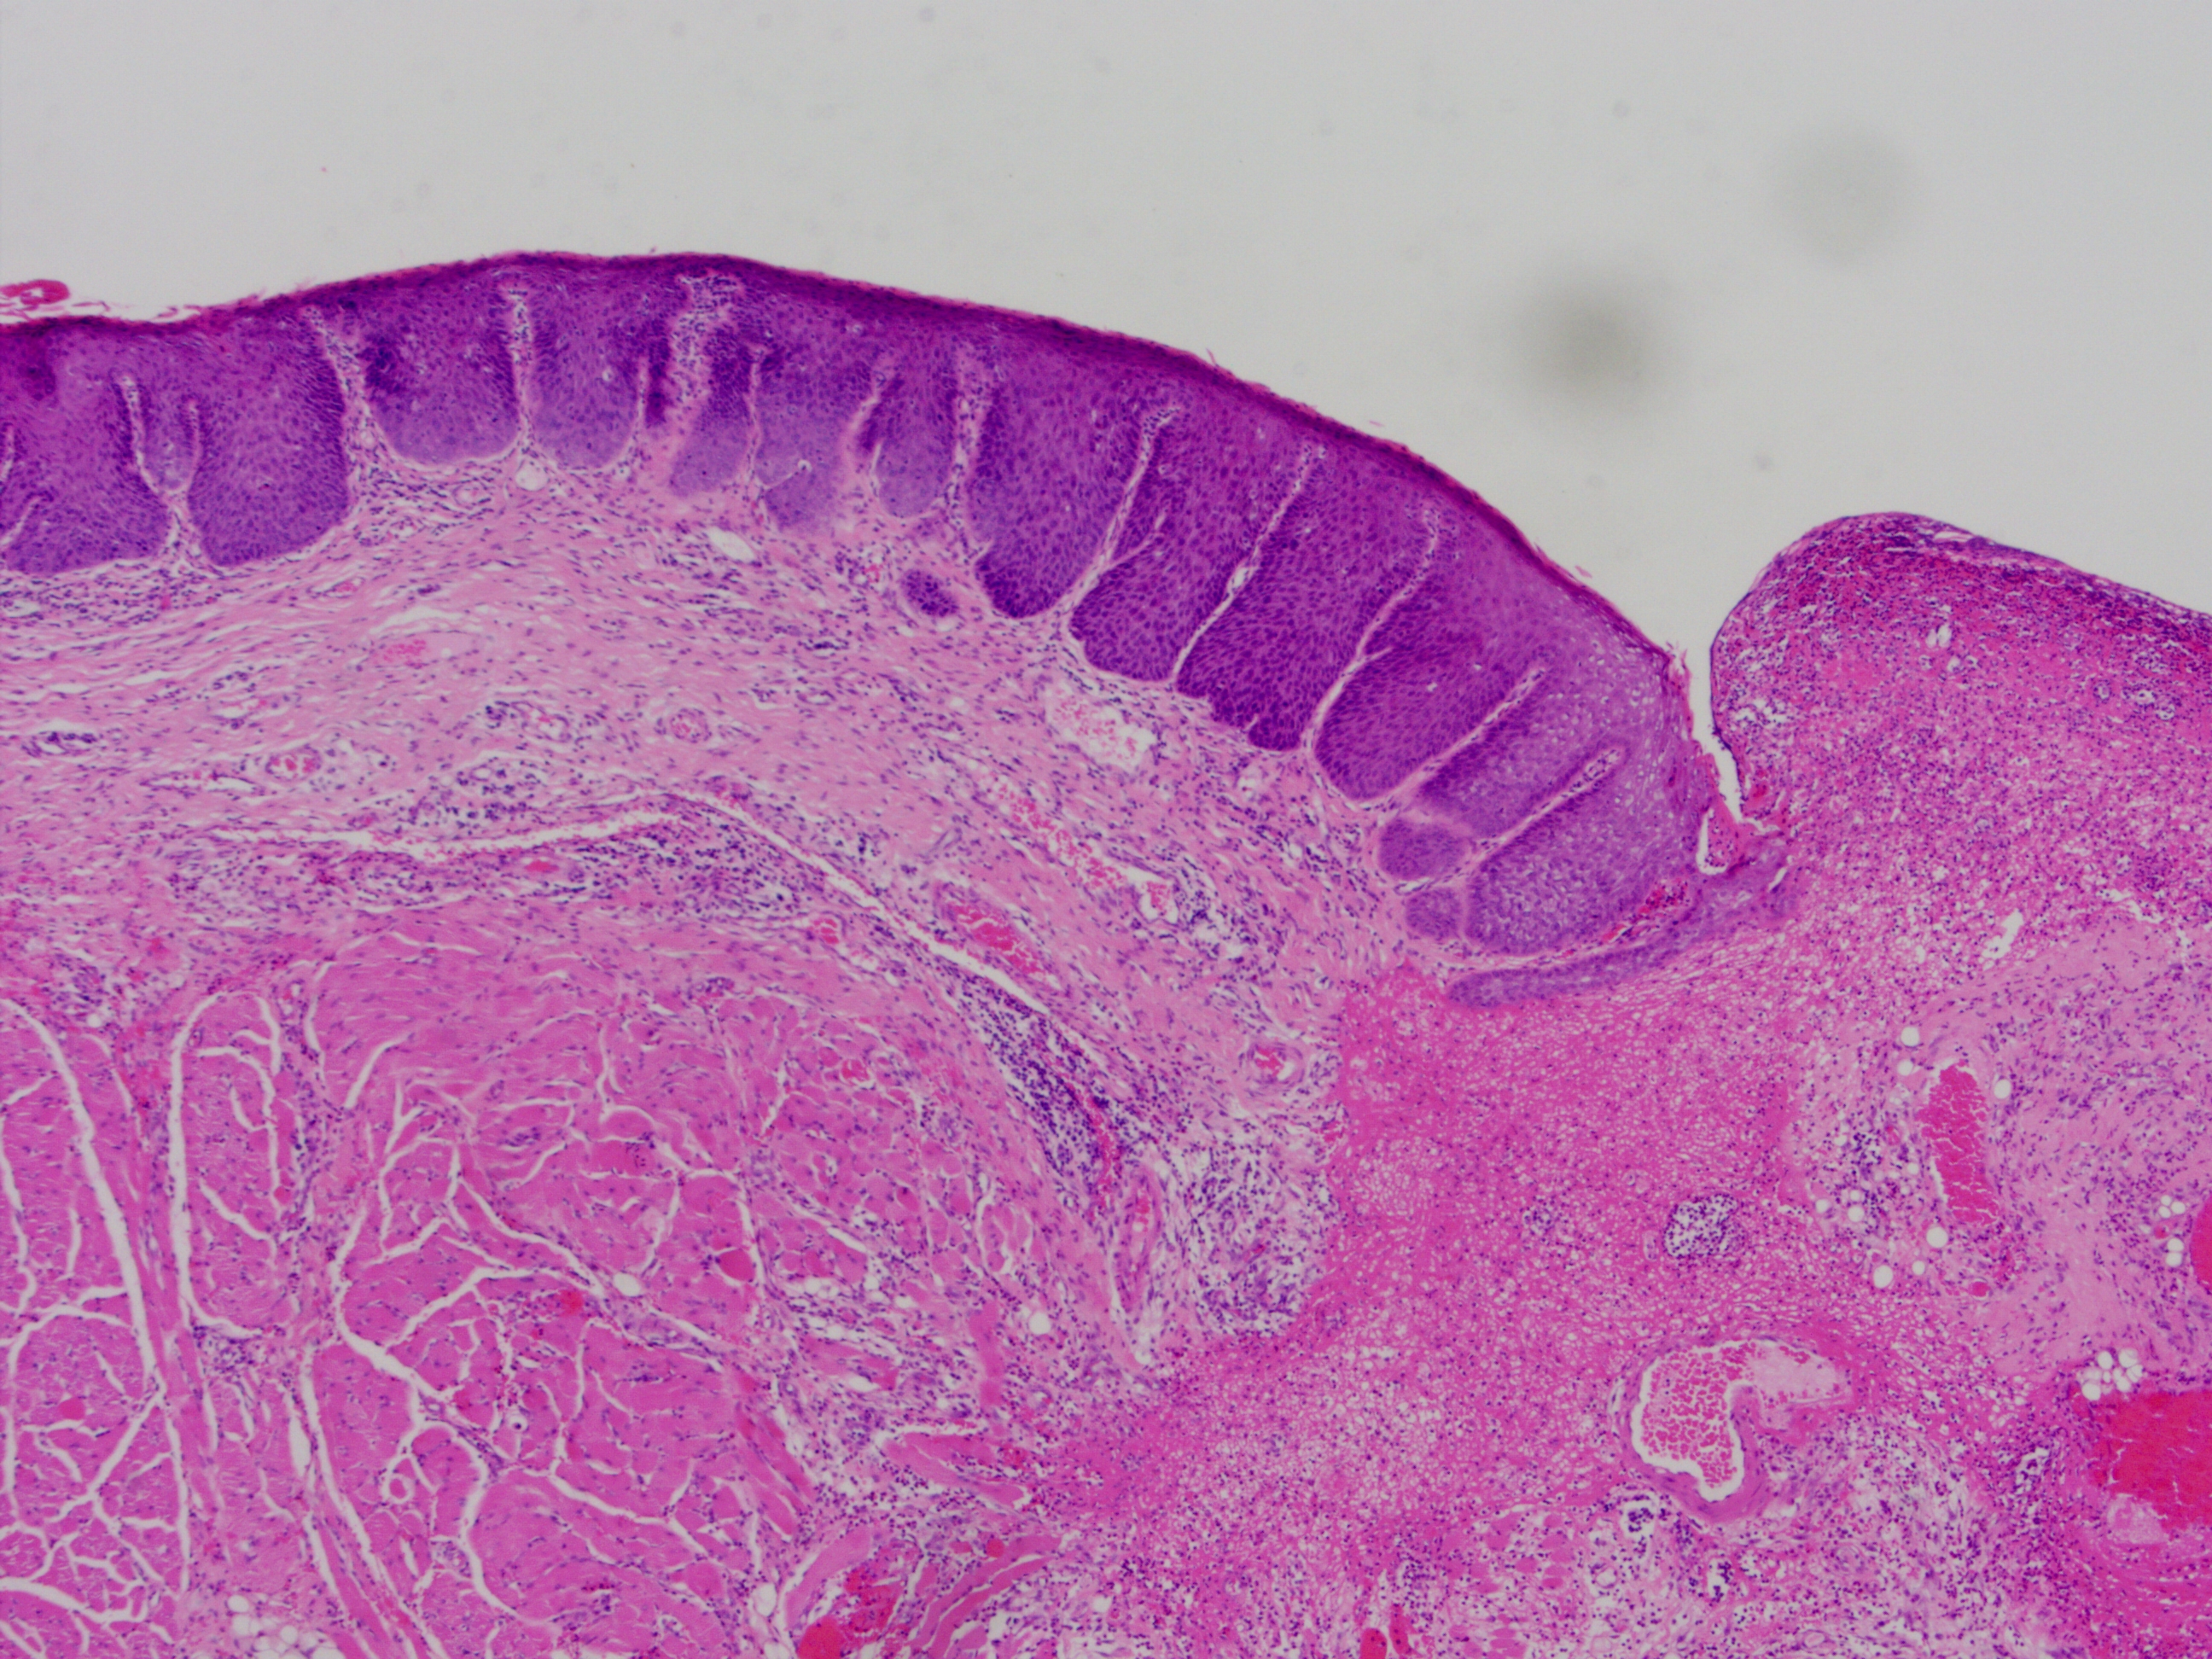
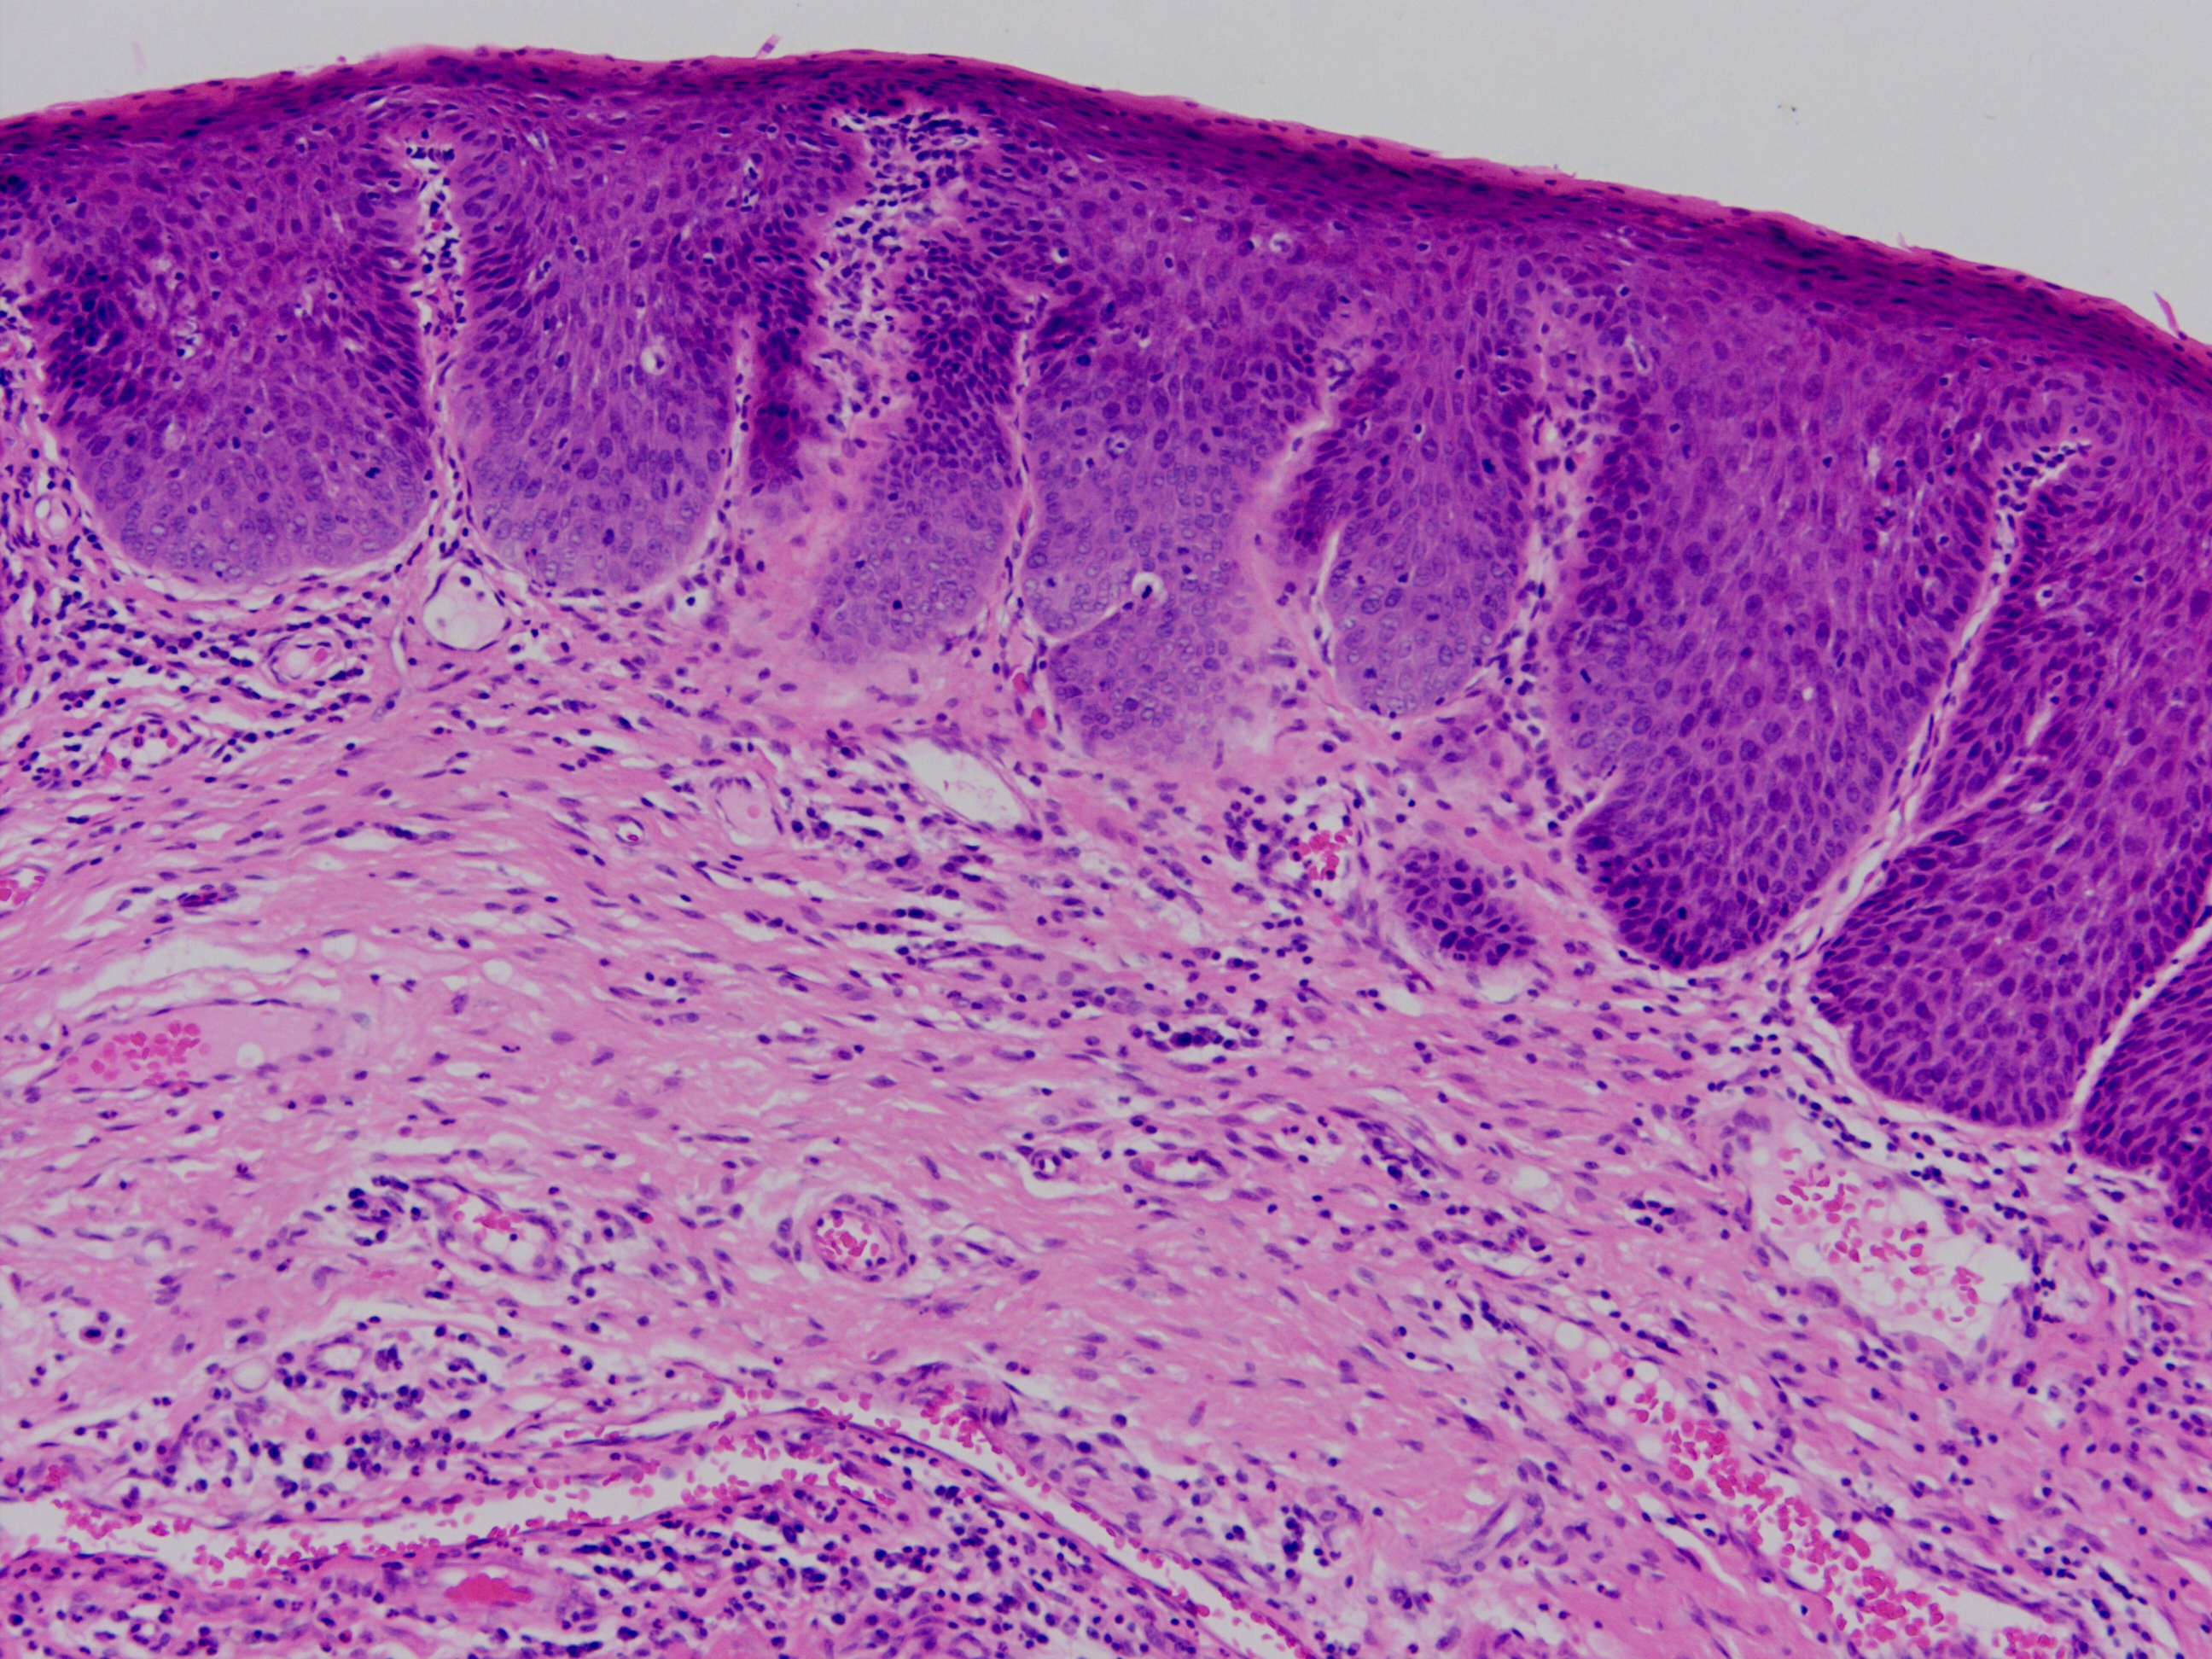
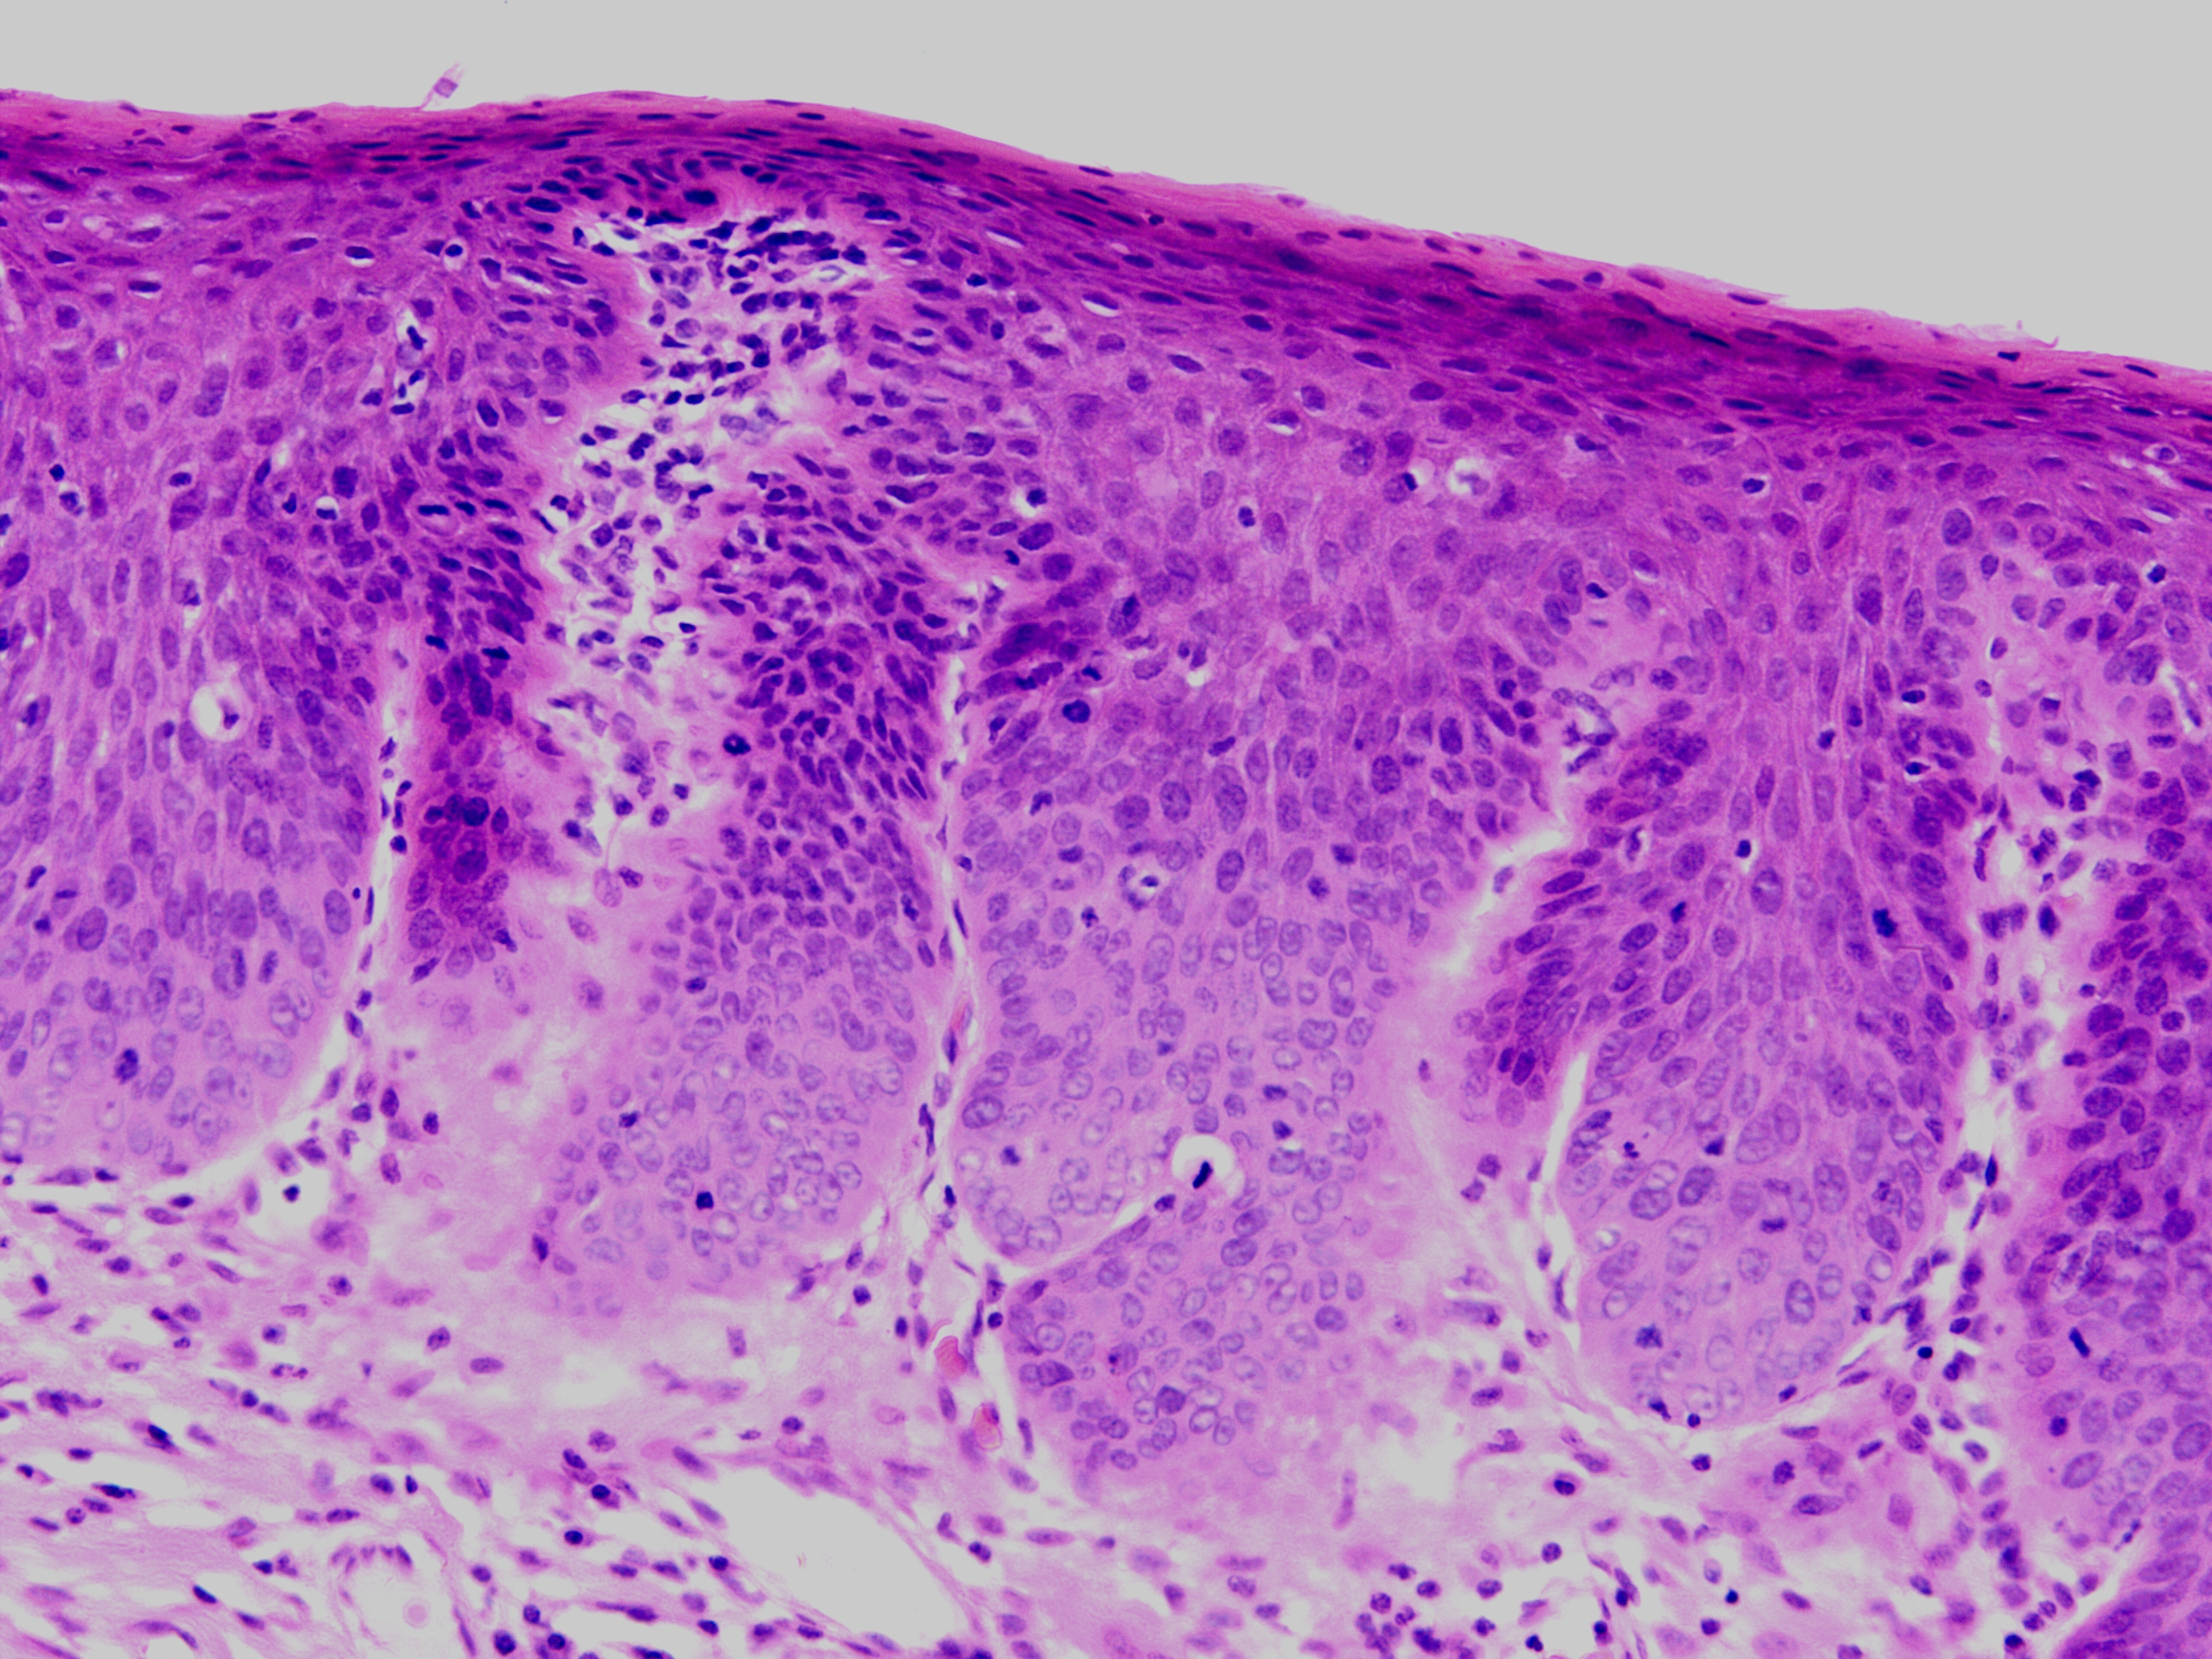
Three microscope photos at total magnifications of 40×, 100× and 200×, in that order: a lesion removed from the tongue, stained with H&E, showing the lesion.
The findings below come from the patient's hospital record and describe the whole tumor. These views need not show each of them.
{
  "diagnosis": "squamous cell carcinoma",
  "differentiation": "well differentiated",
  "recorded_in_chart": {
    "vascular_invasion": false,
    "perineural_invasion": false,
    "lymph_node_metastasis": false,
    "surgical_margin": "clear of tumor"
  }
}